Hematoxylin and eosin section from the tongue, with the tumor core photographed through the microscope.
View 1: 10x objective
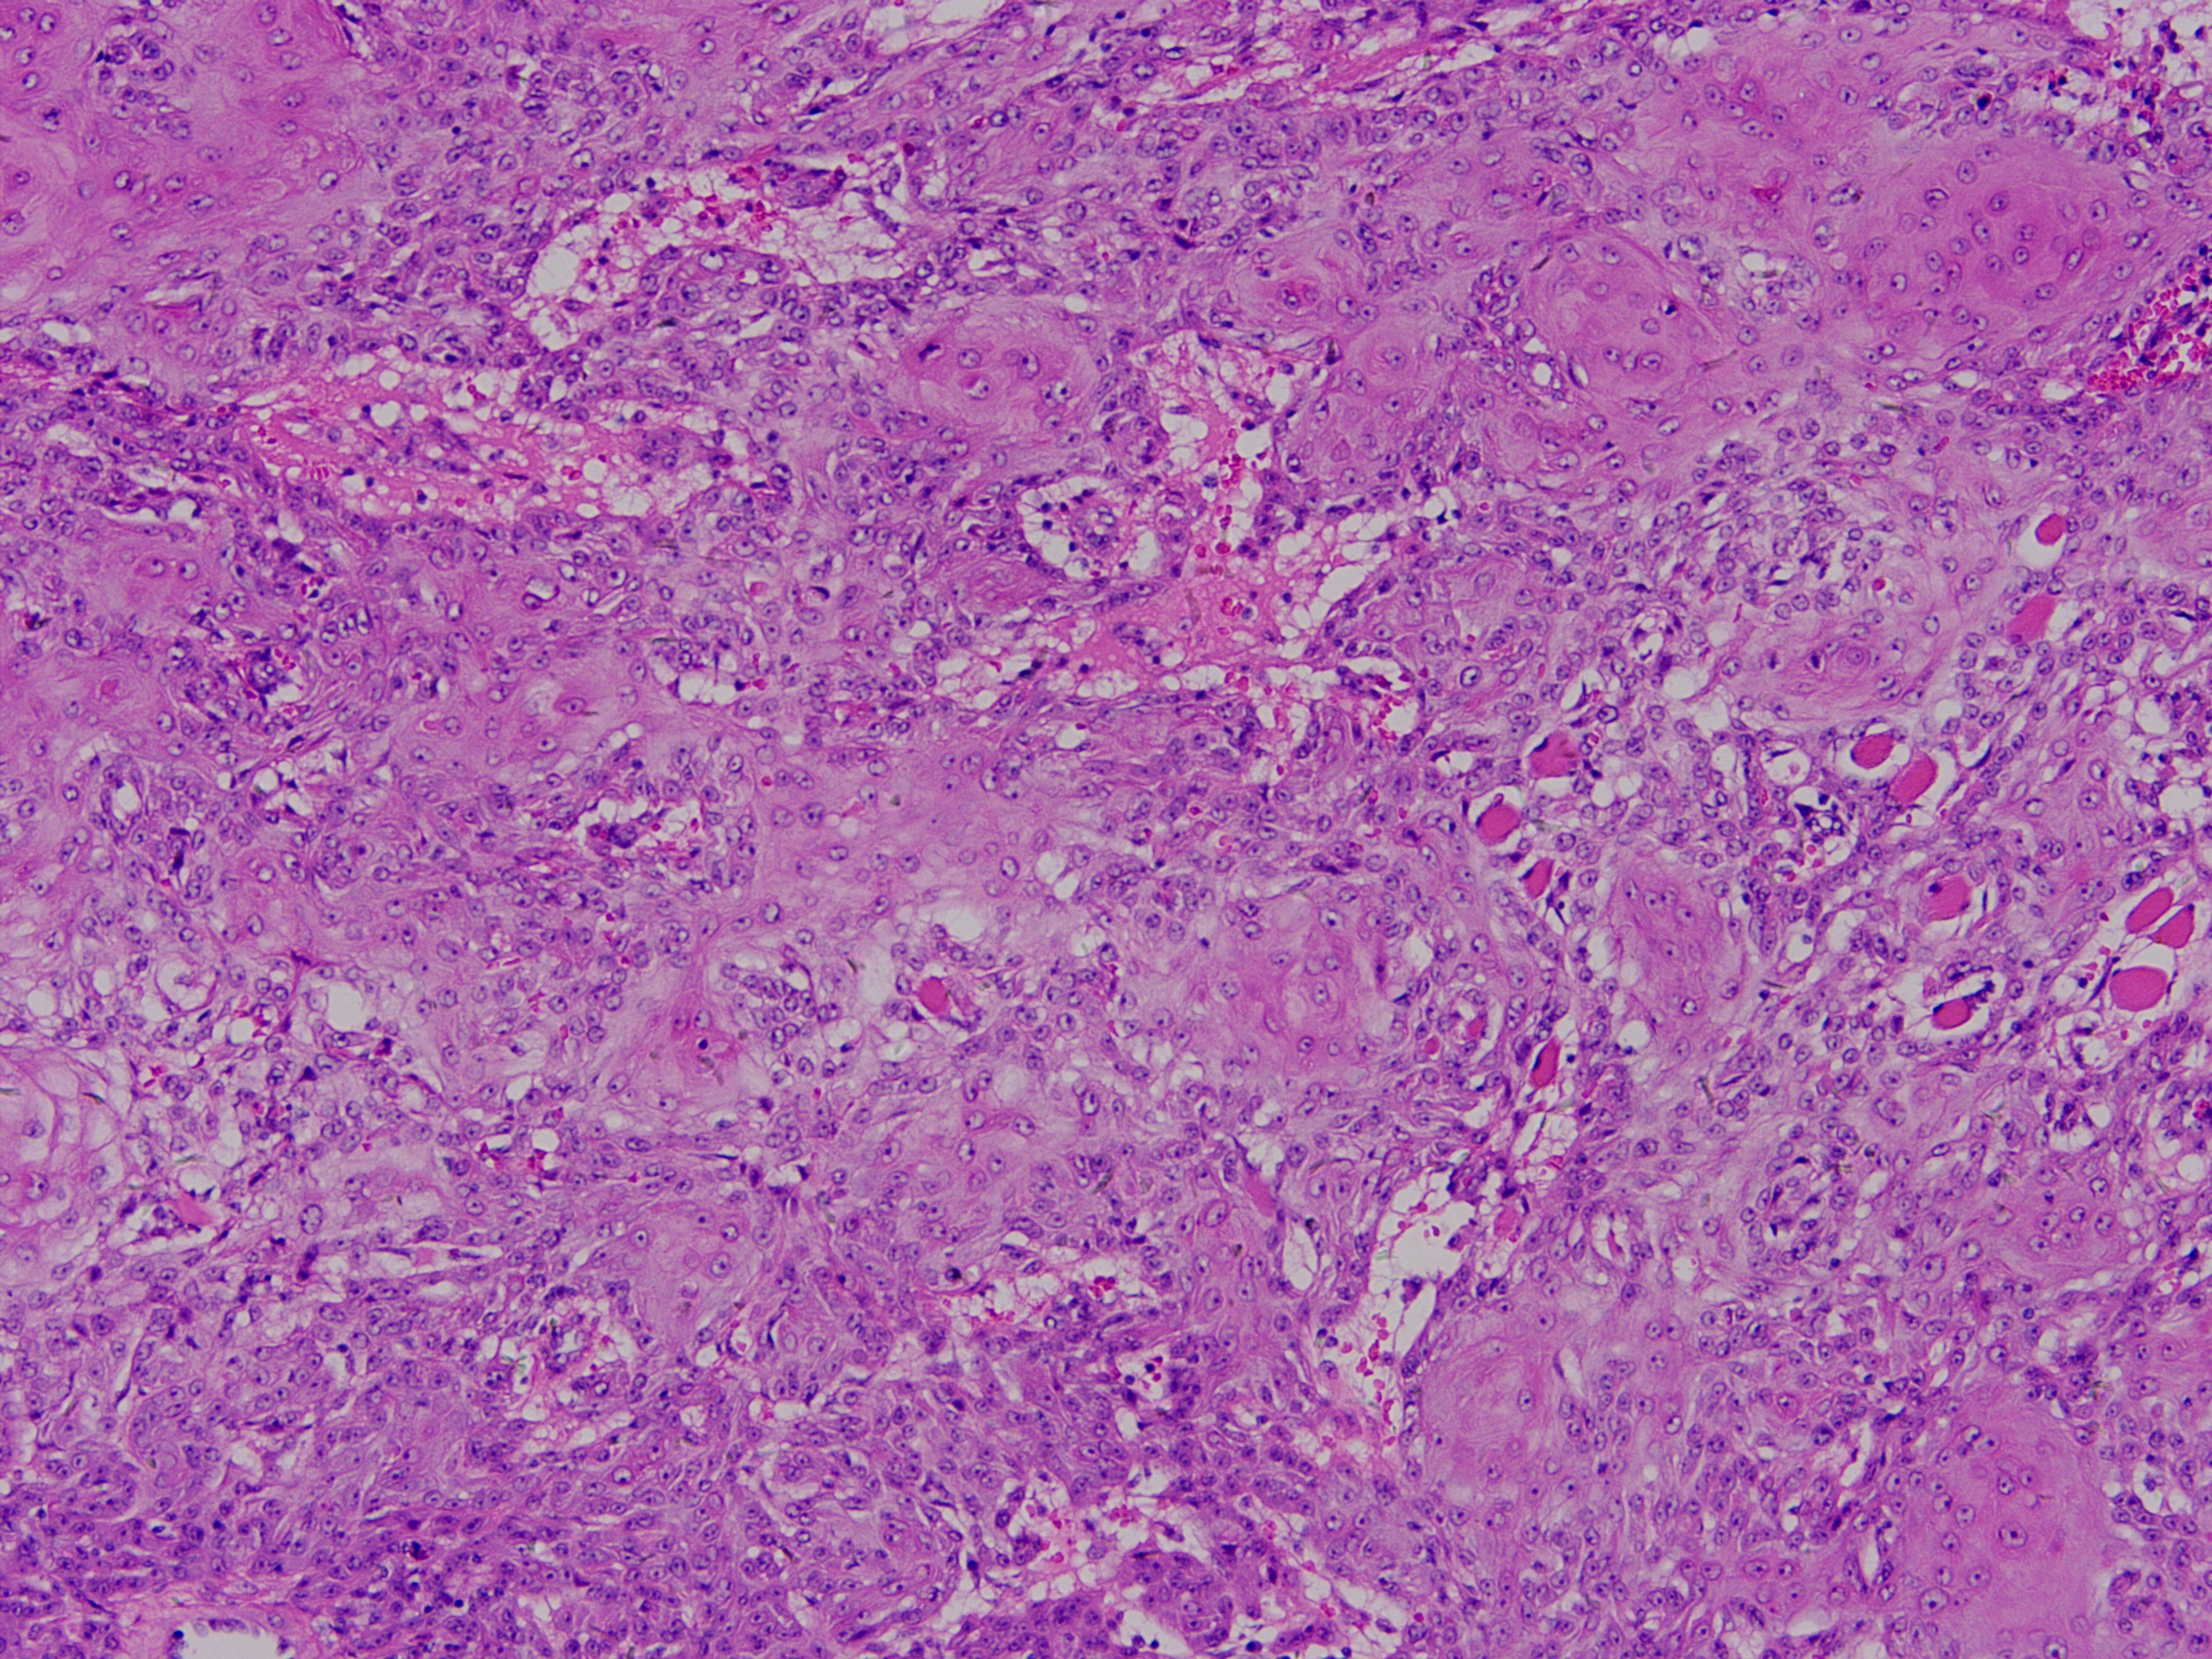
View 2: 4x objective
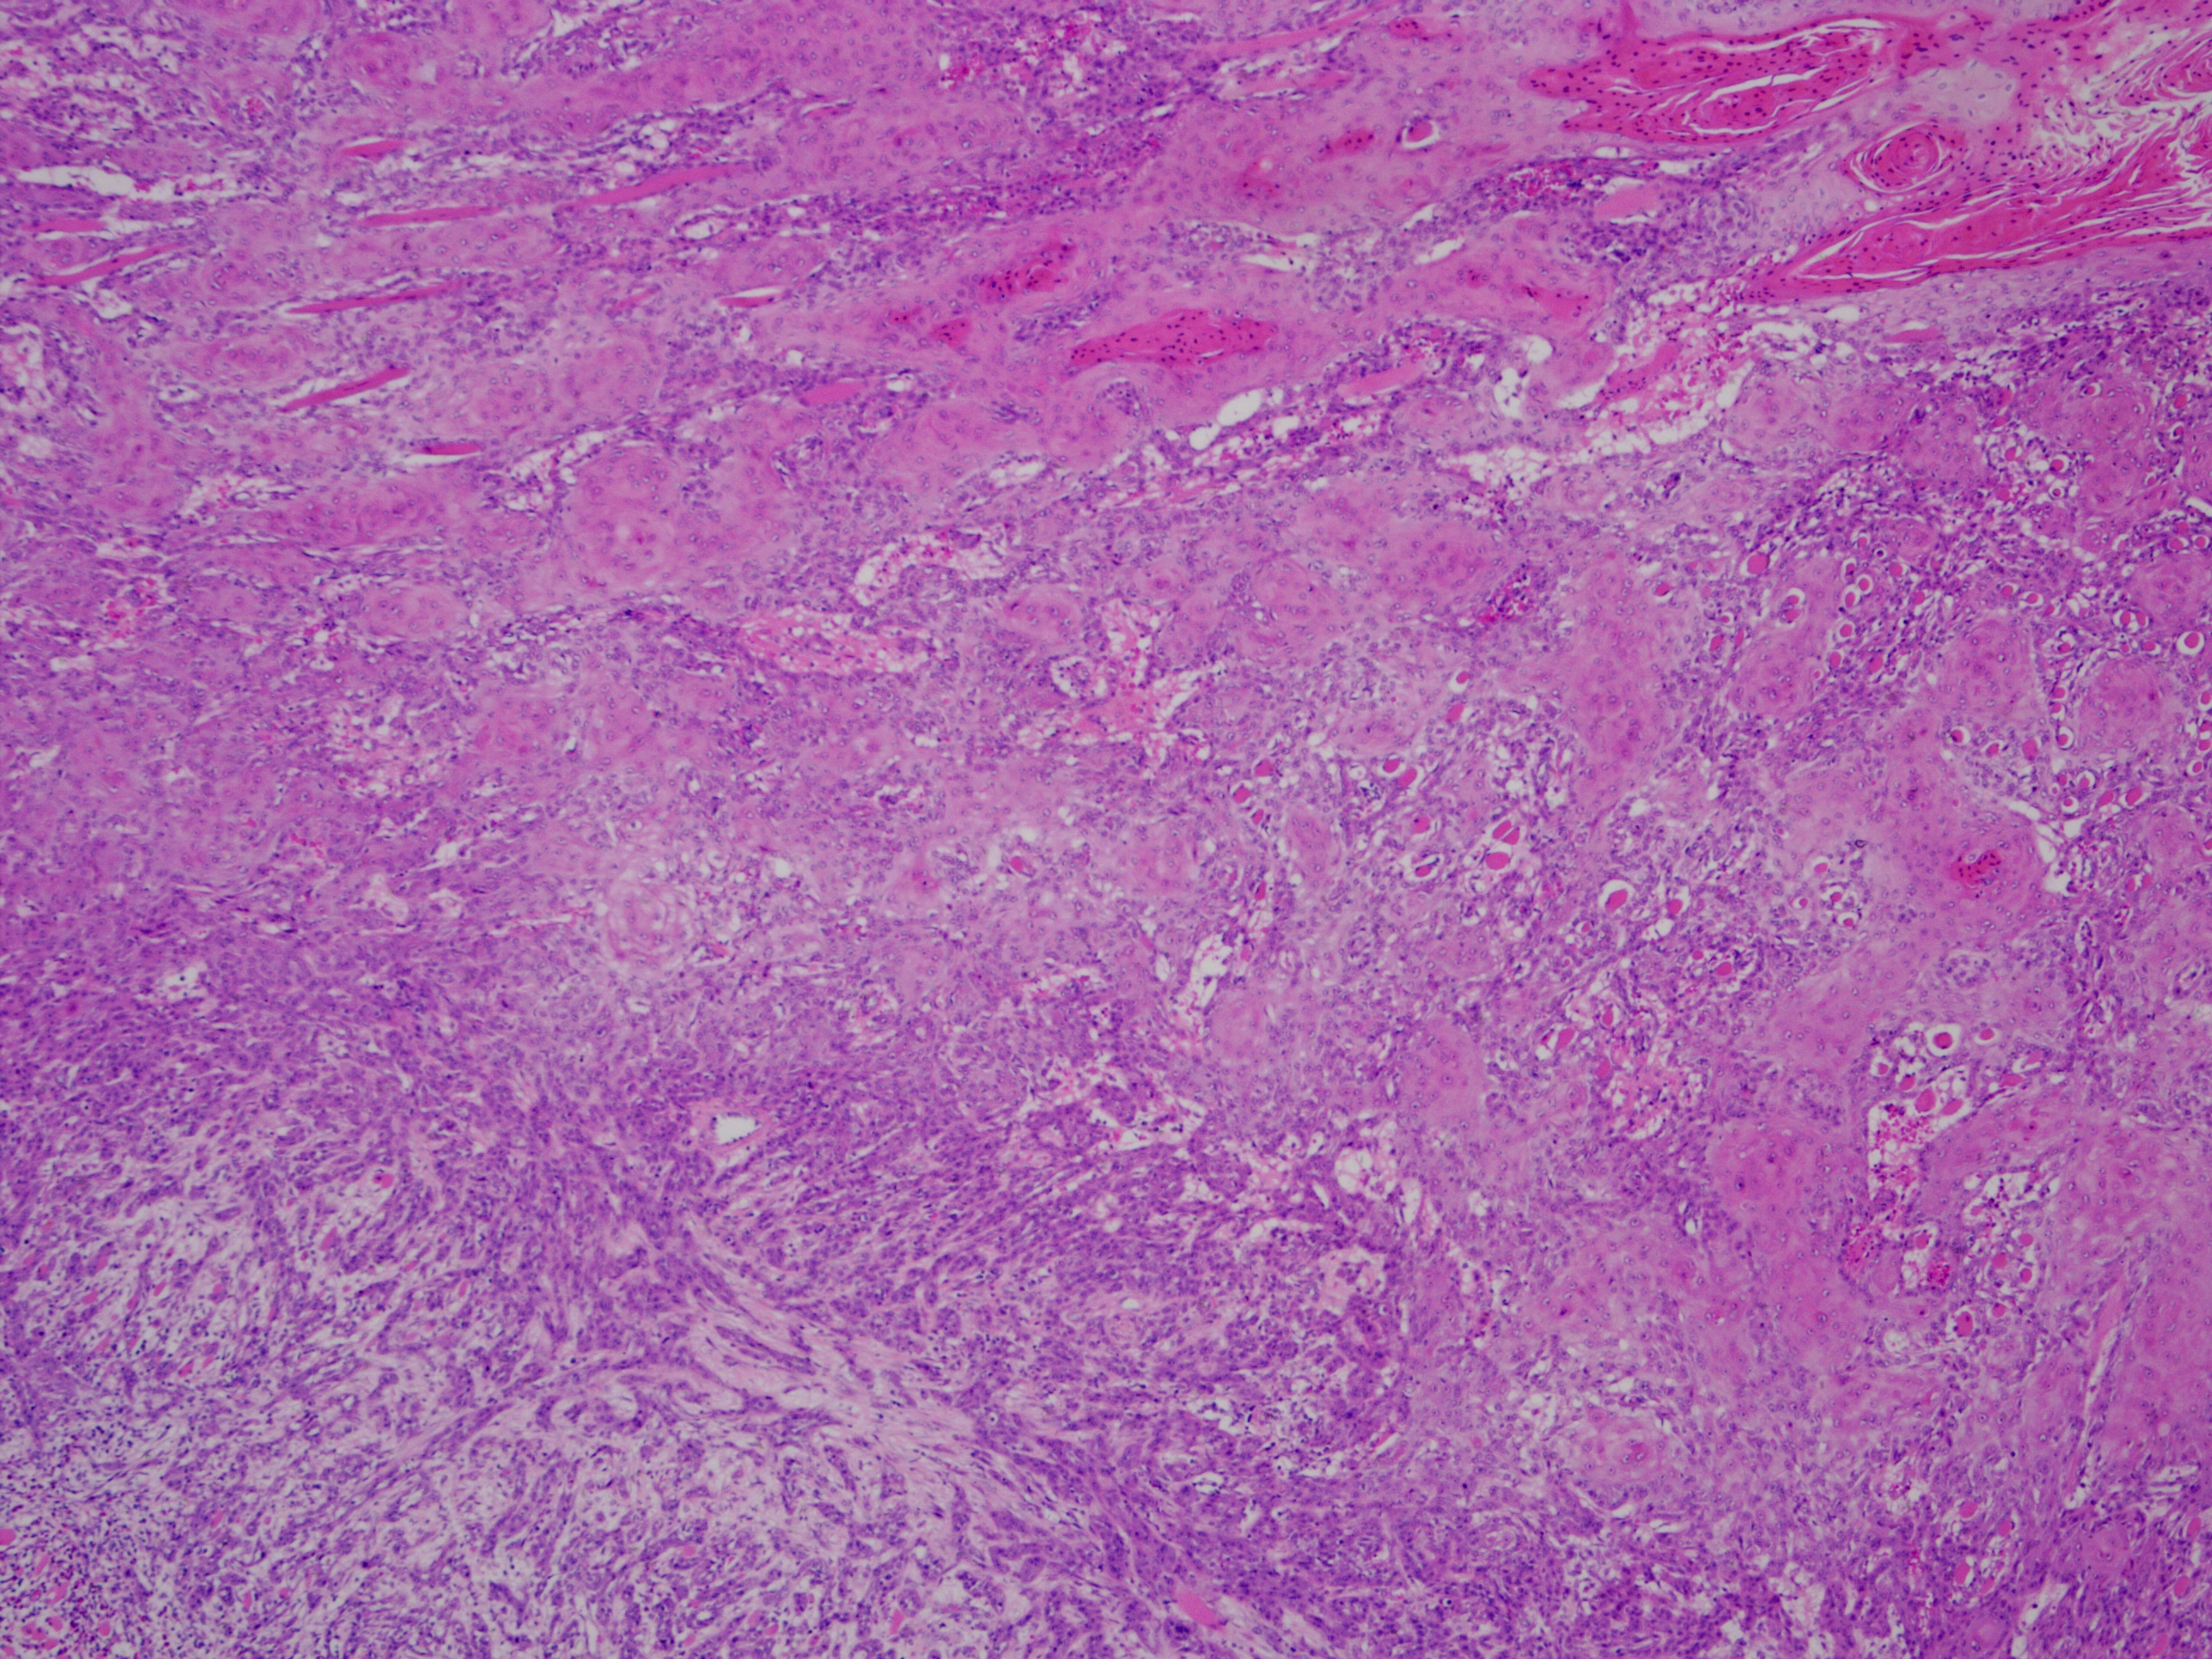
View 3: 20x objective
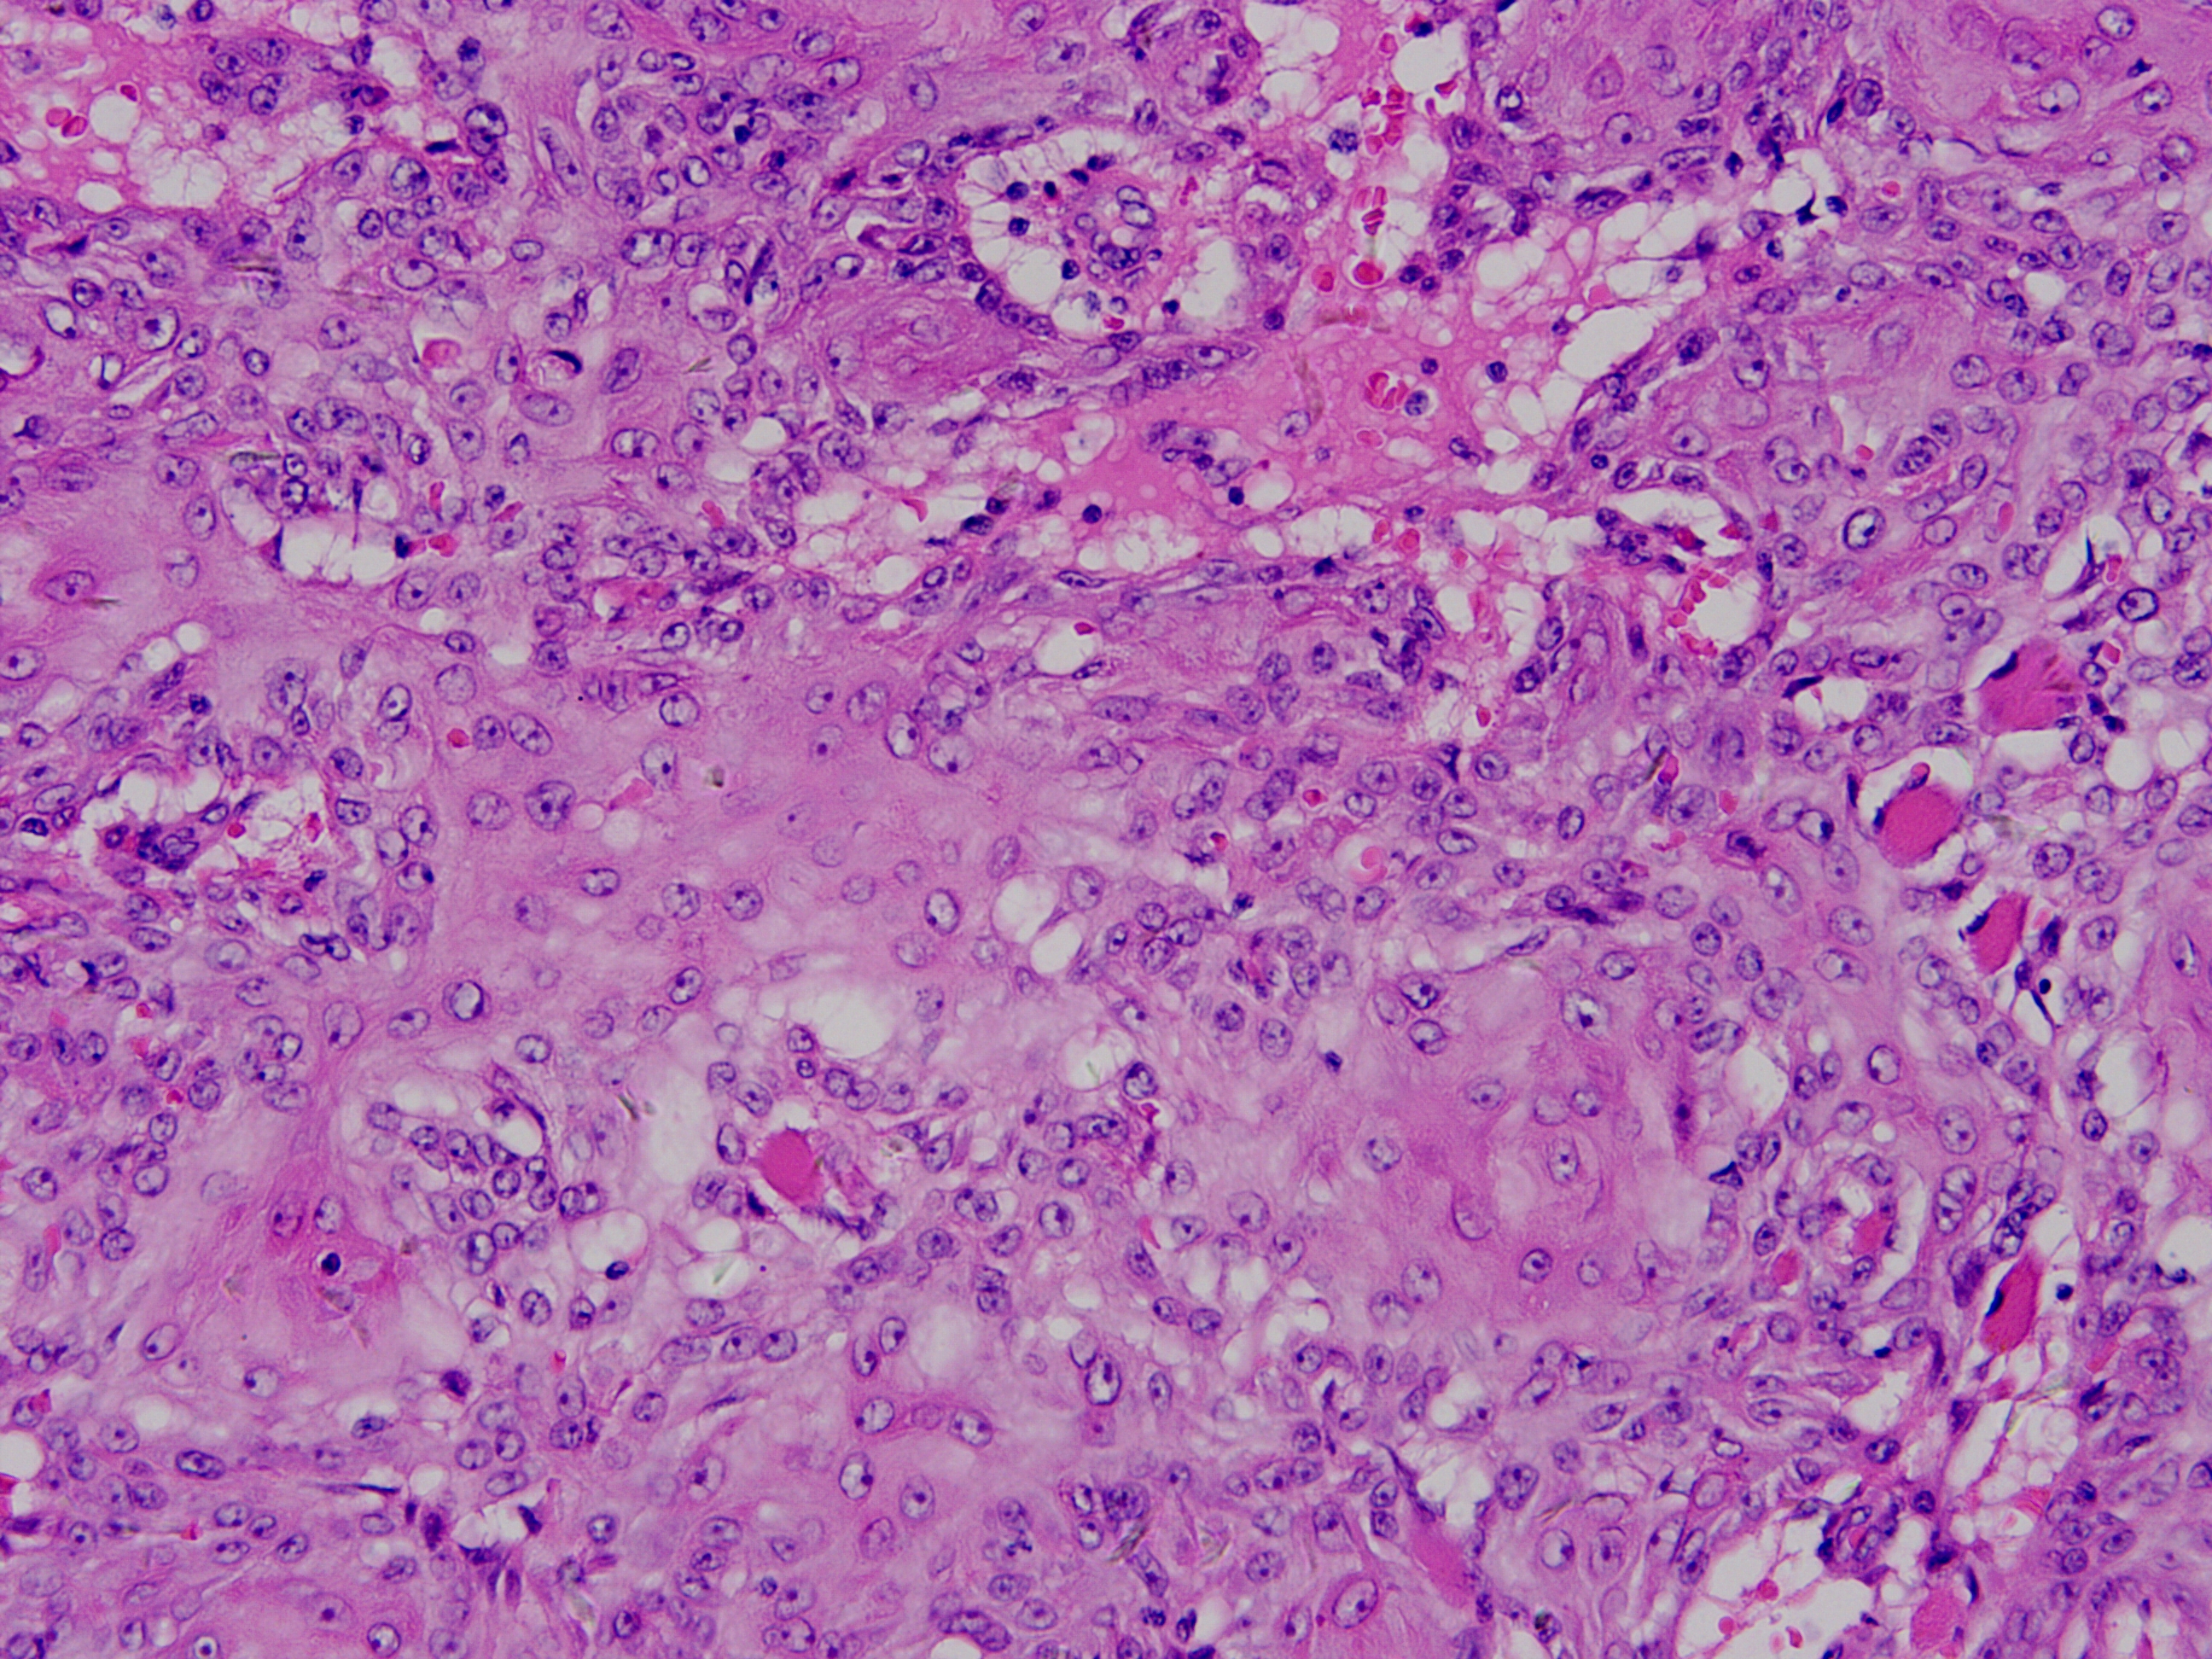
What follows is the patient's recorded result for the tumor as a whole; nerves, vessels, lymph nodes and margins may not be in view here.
{
  "diagnosis": "oral squamous cell carcinoma",
  "differentiation": "moderately differentiated",
  "recorded_in_chart": {
    "perineural_invasion": false,
    "vascular_invasion": false,
    "lymph_node_metastasis": true,
    "resection_margin": "clear of tumor"
  }
}